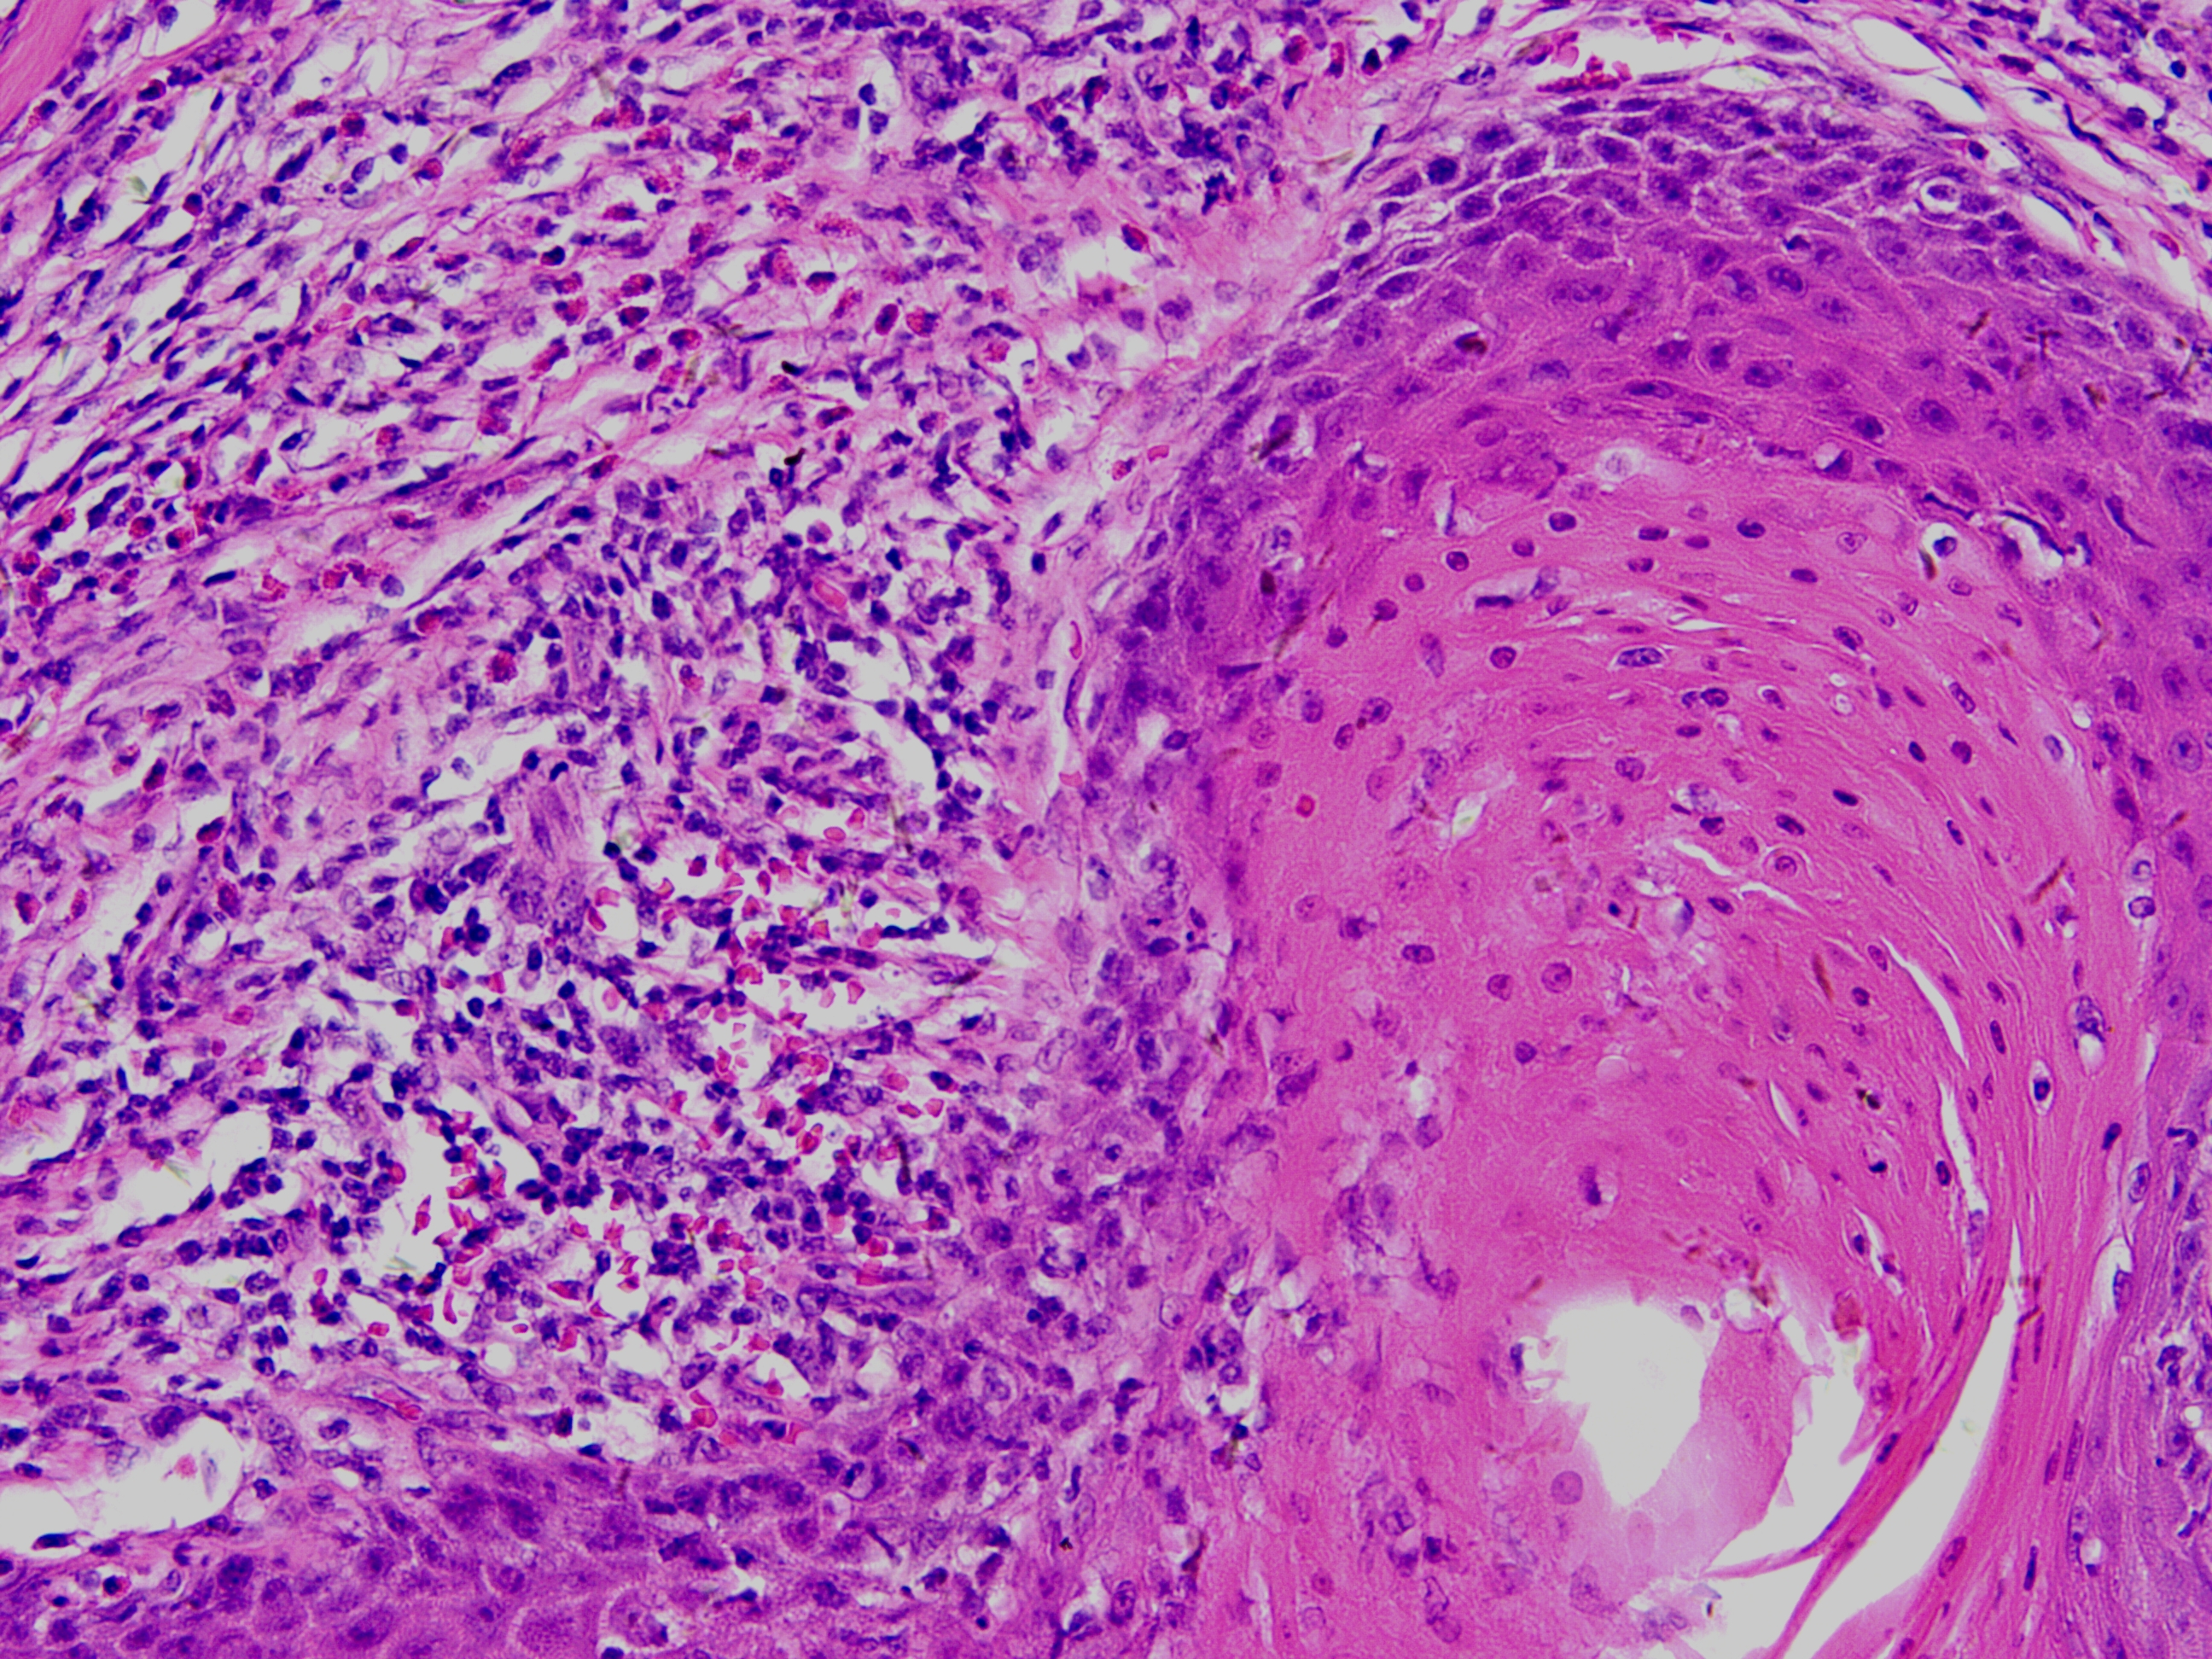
View 1: original magnification ×200.
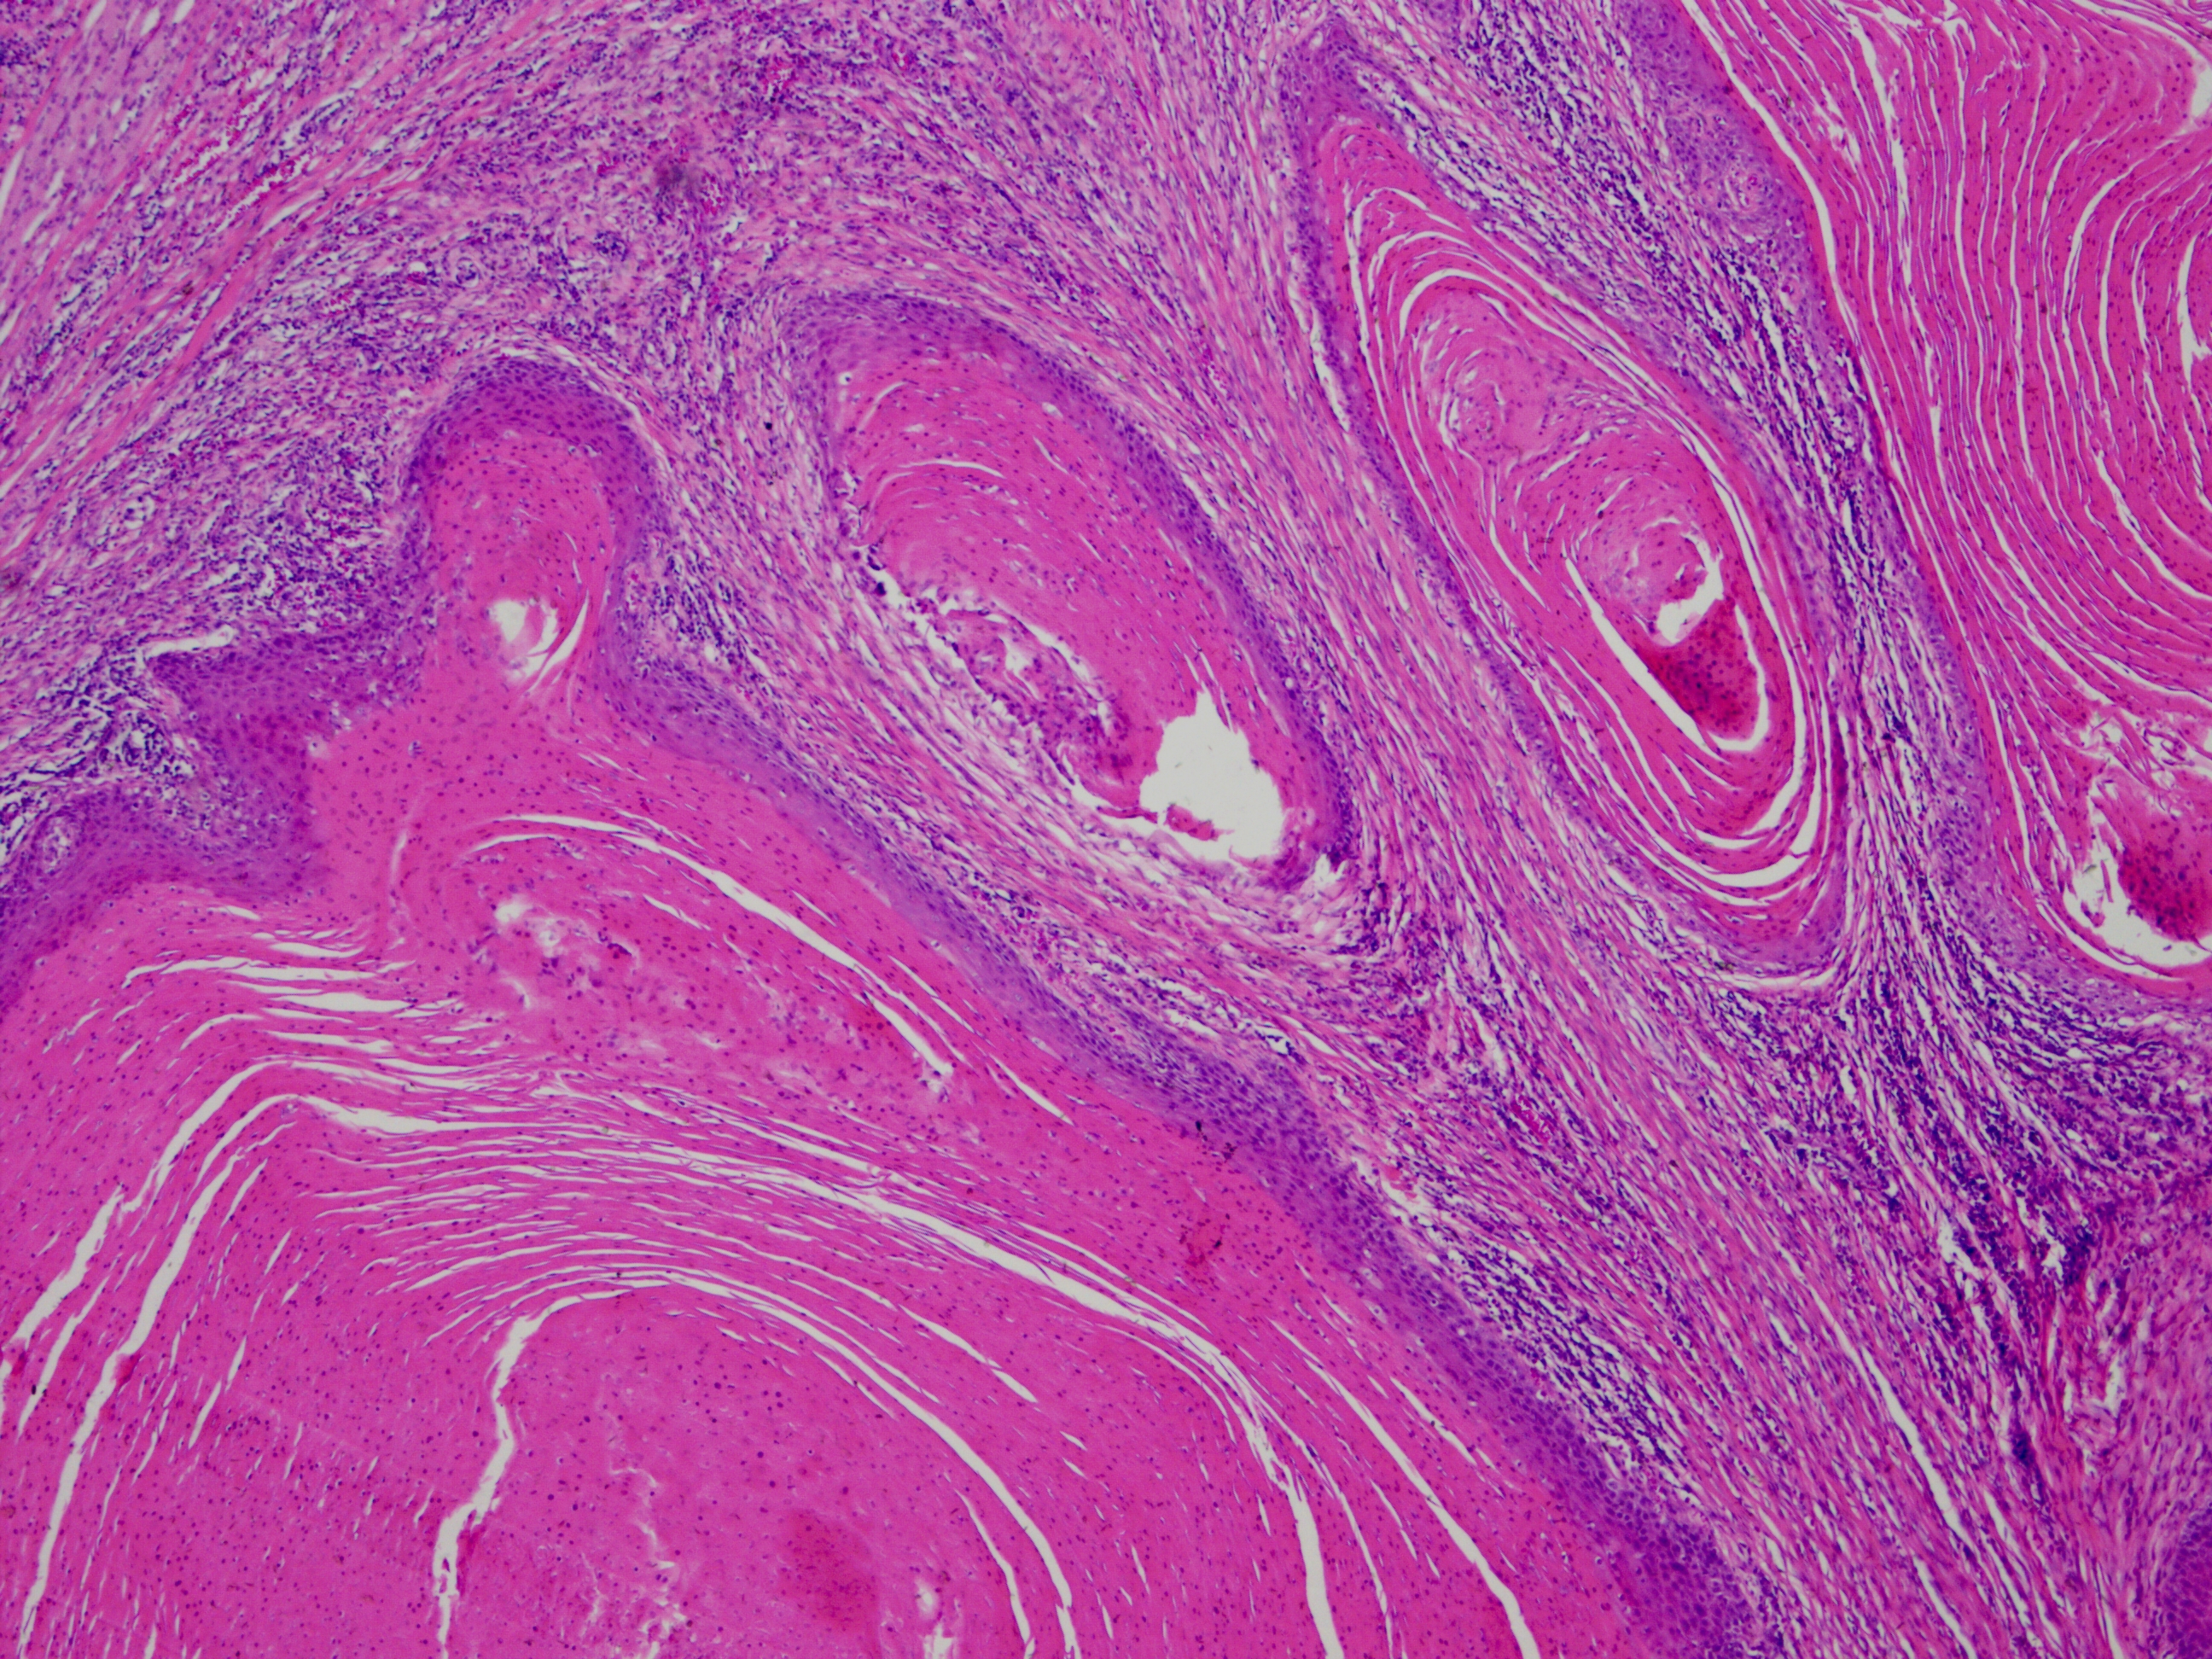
View 2: original magnification ×40.
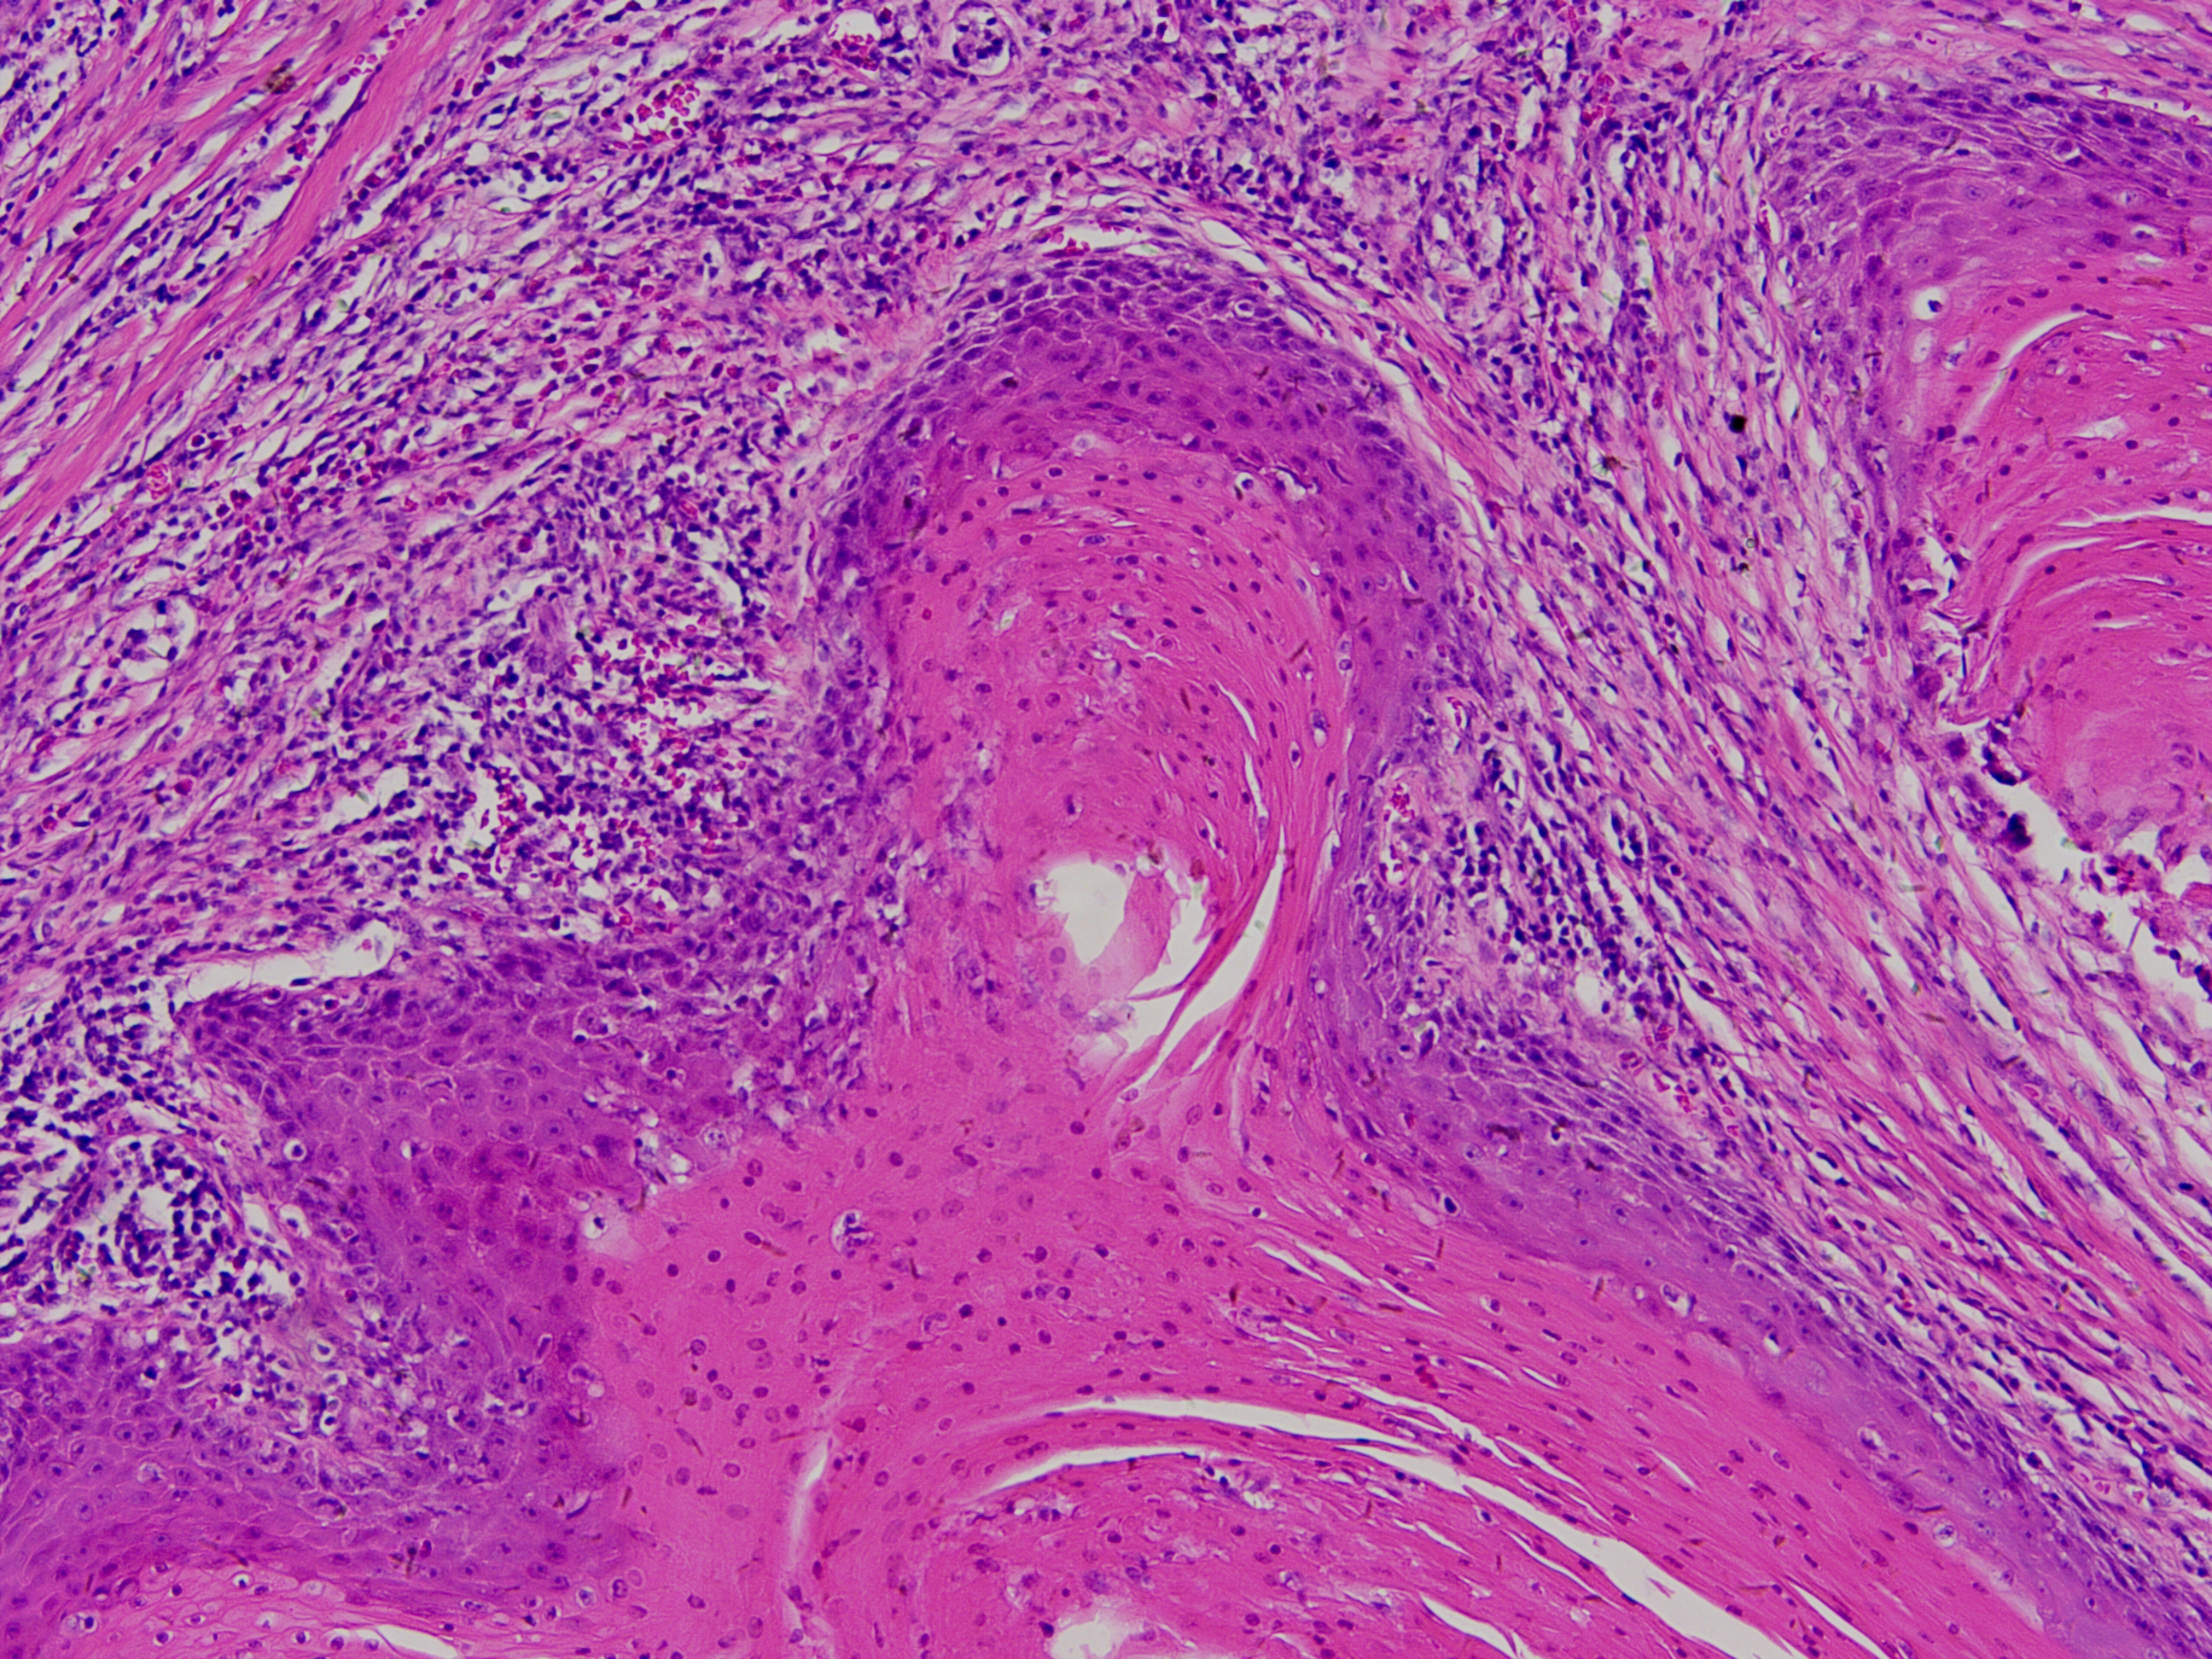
View 3: original magnification ×100.
Light microscopy, hematoxylin and eosin stain, tissue from the gingiva or jaw. In view is the tumor core.
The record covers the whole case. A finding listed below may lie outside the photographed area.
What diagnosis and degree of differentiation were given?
Well differentiated squamous cell carcinoma of the gingiva or jaw.
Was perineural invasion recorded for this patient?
No.
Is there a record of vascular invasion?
No.
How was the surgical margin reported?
Clear of tumor.